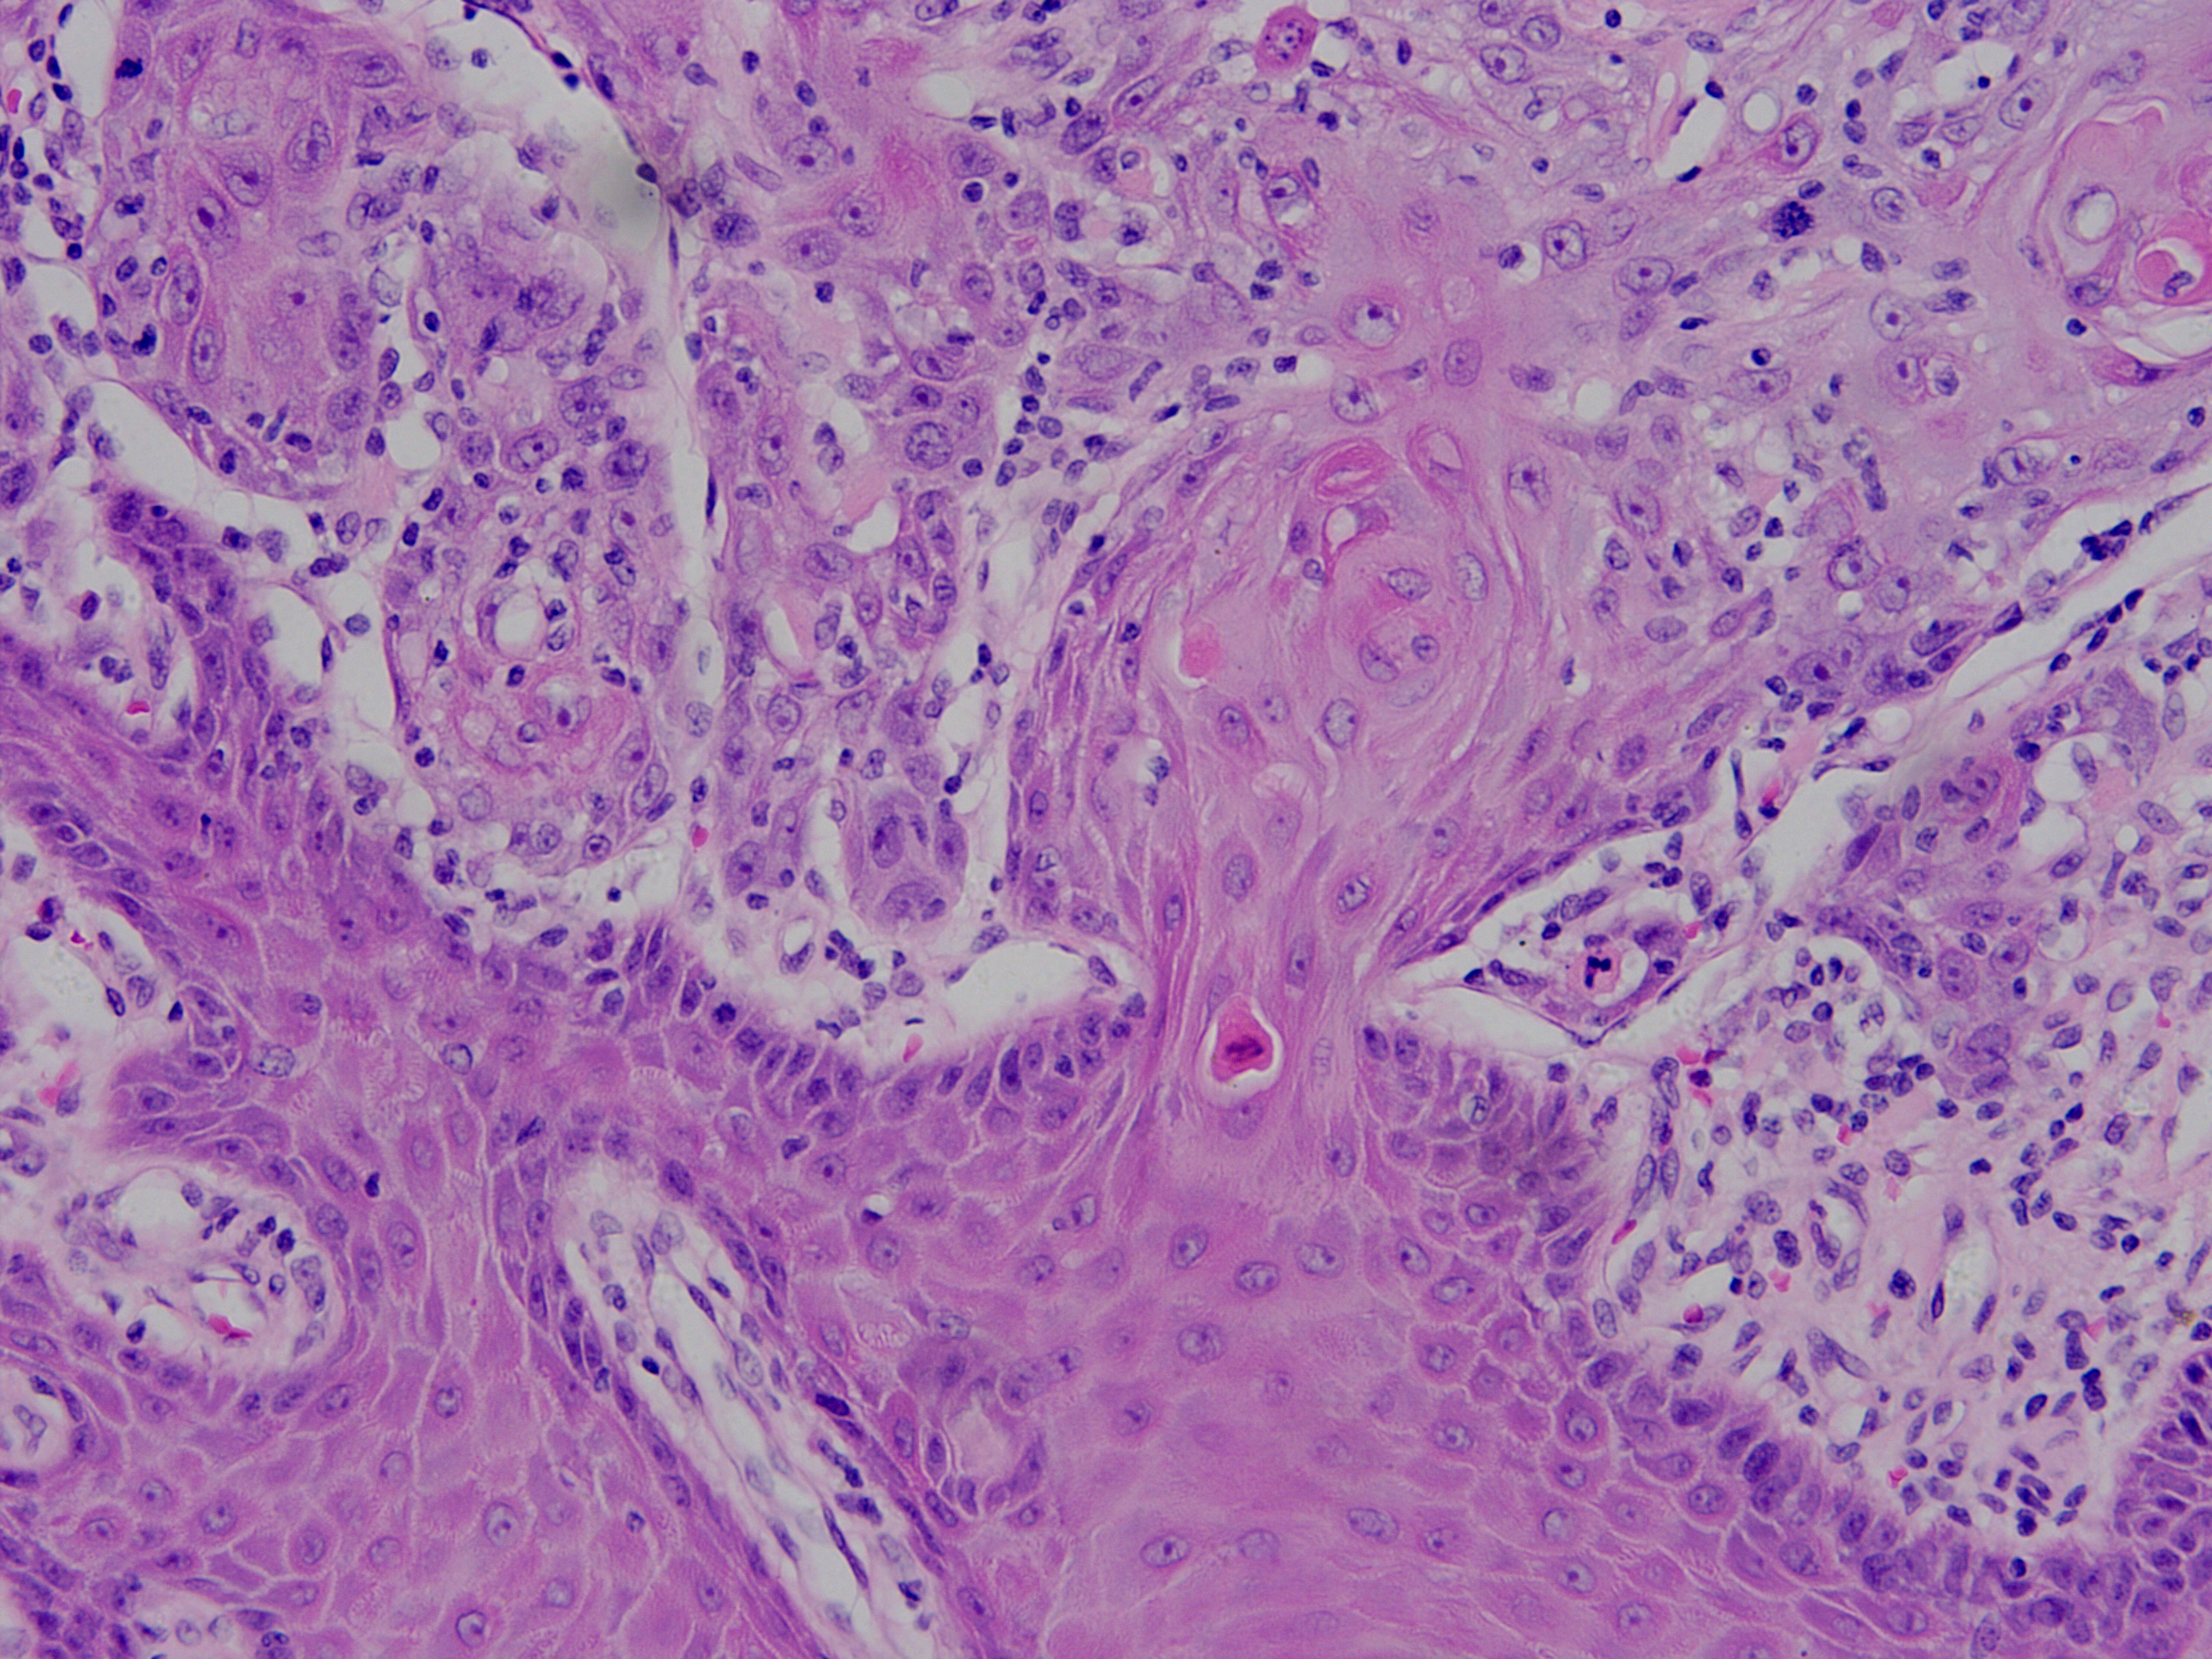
(H&E, total magnification 200×)
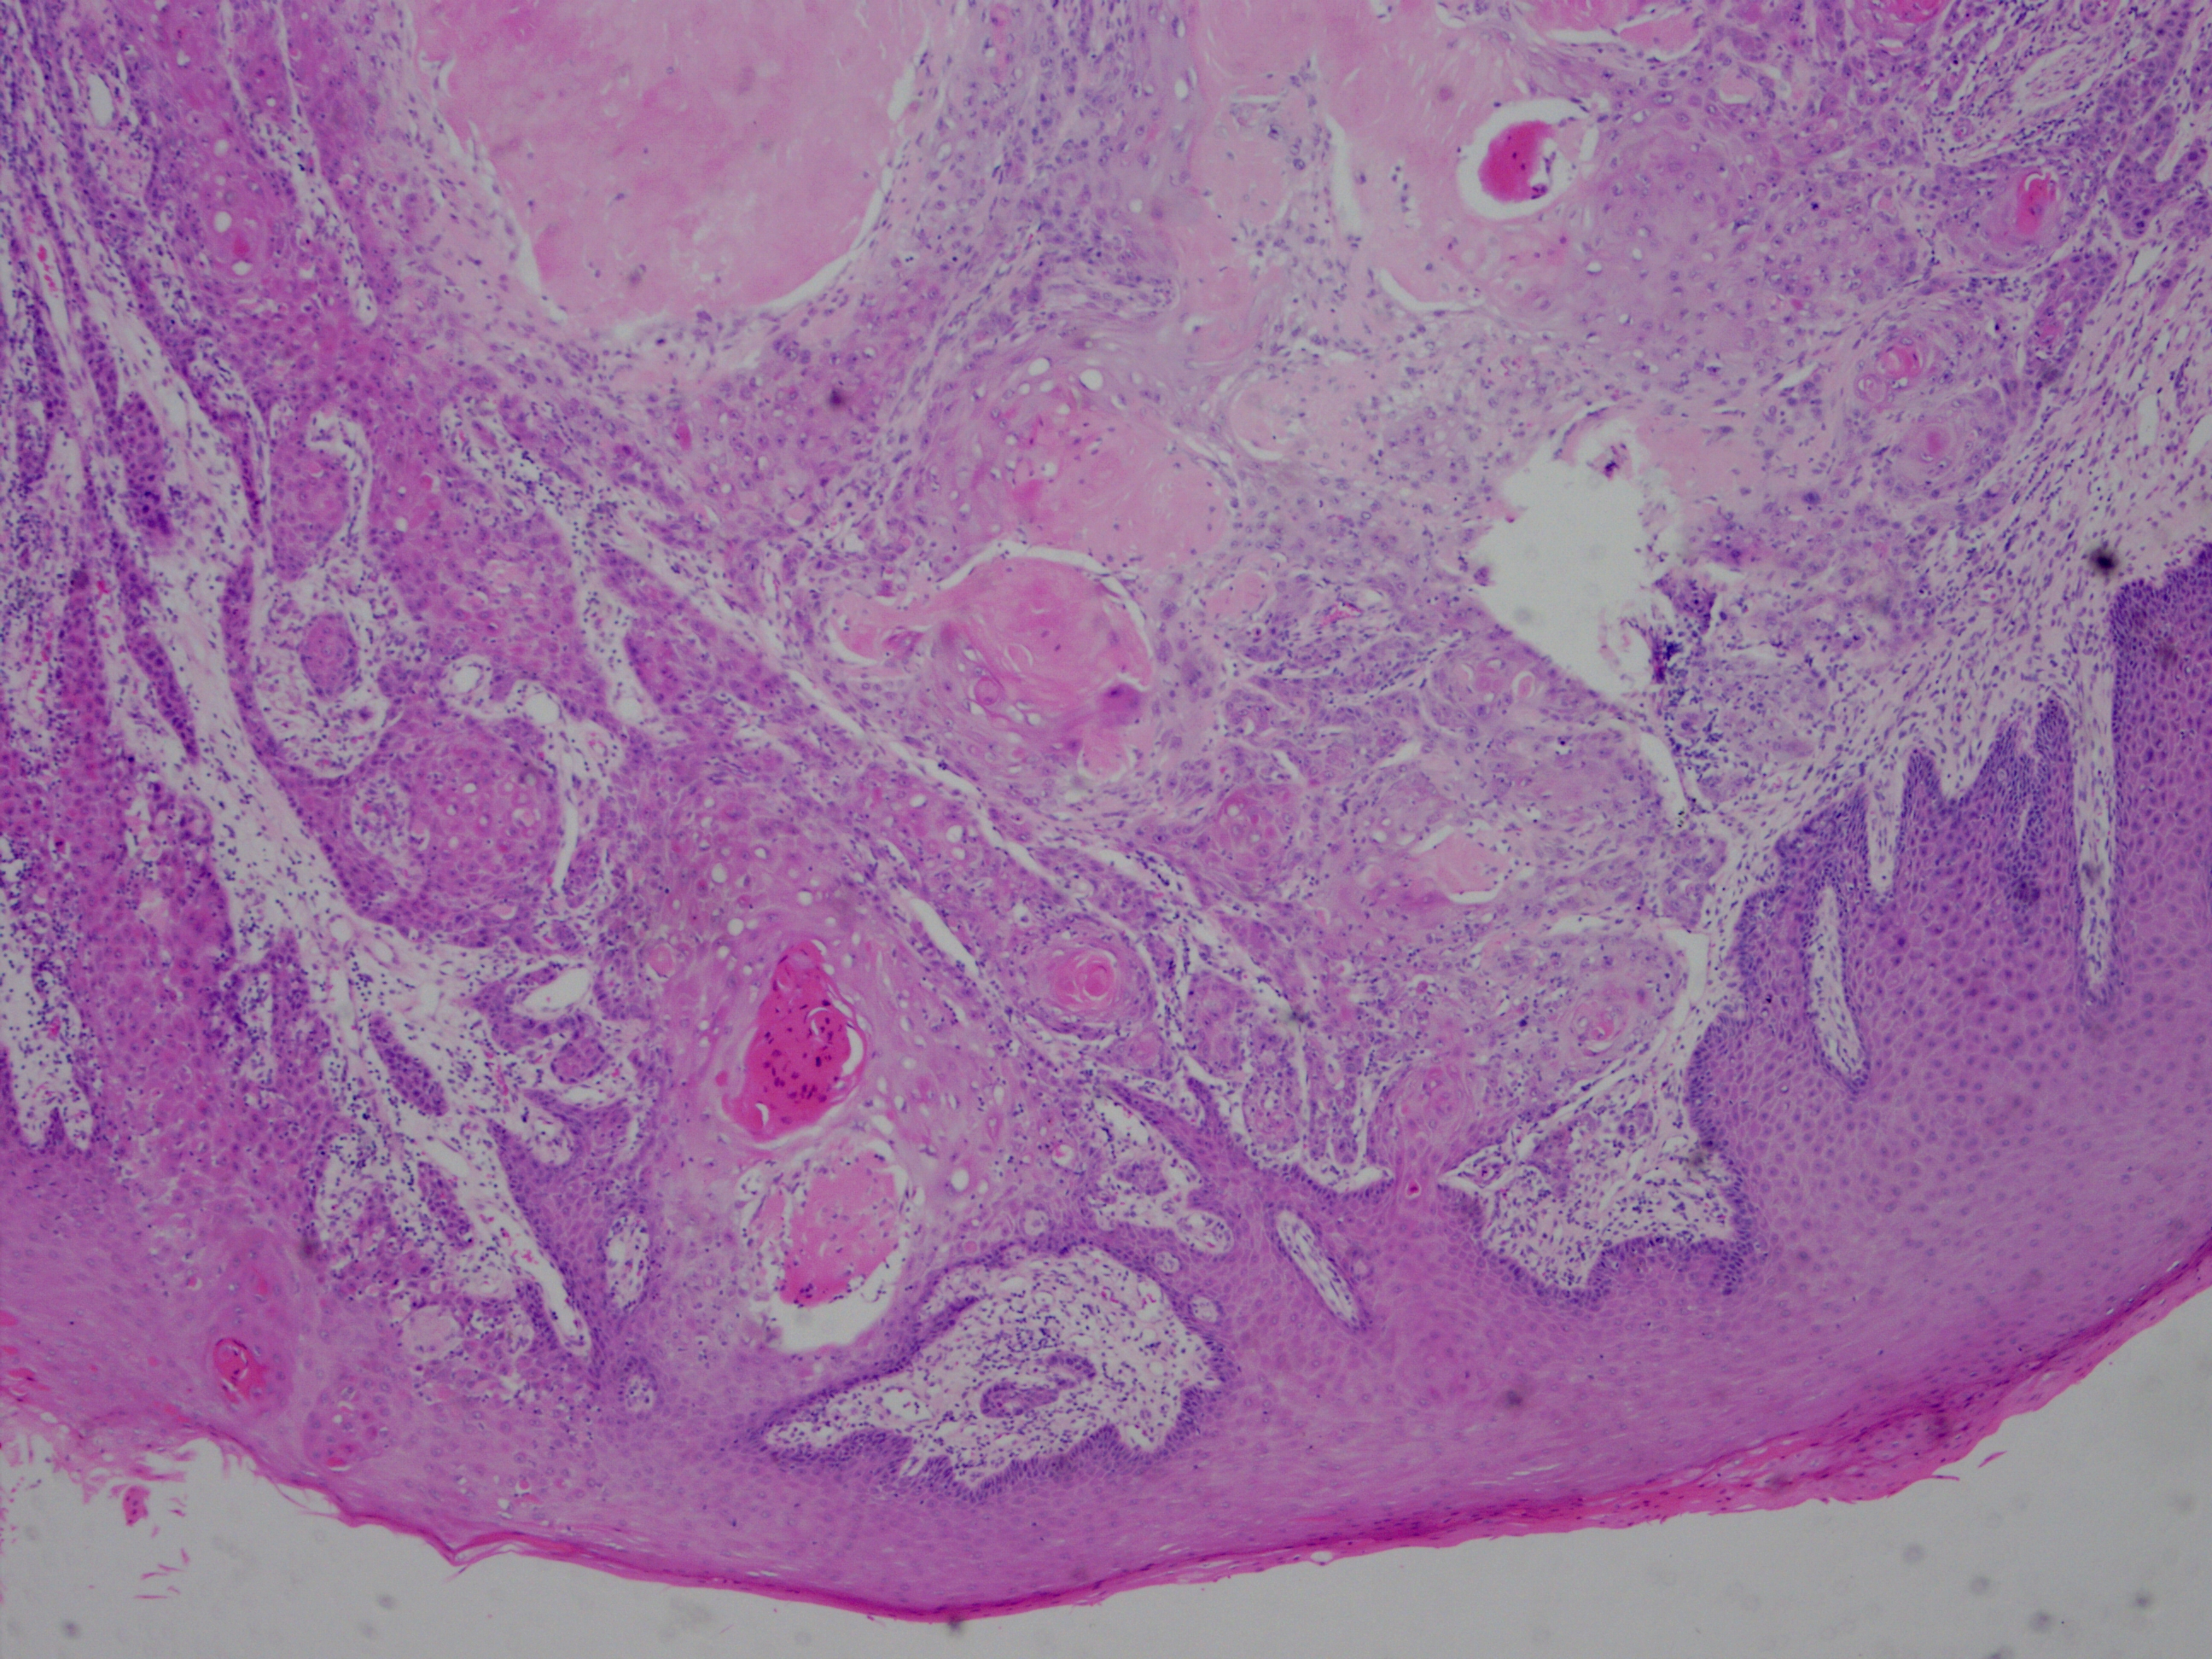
(H&E, total magnification 40×)
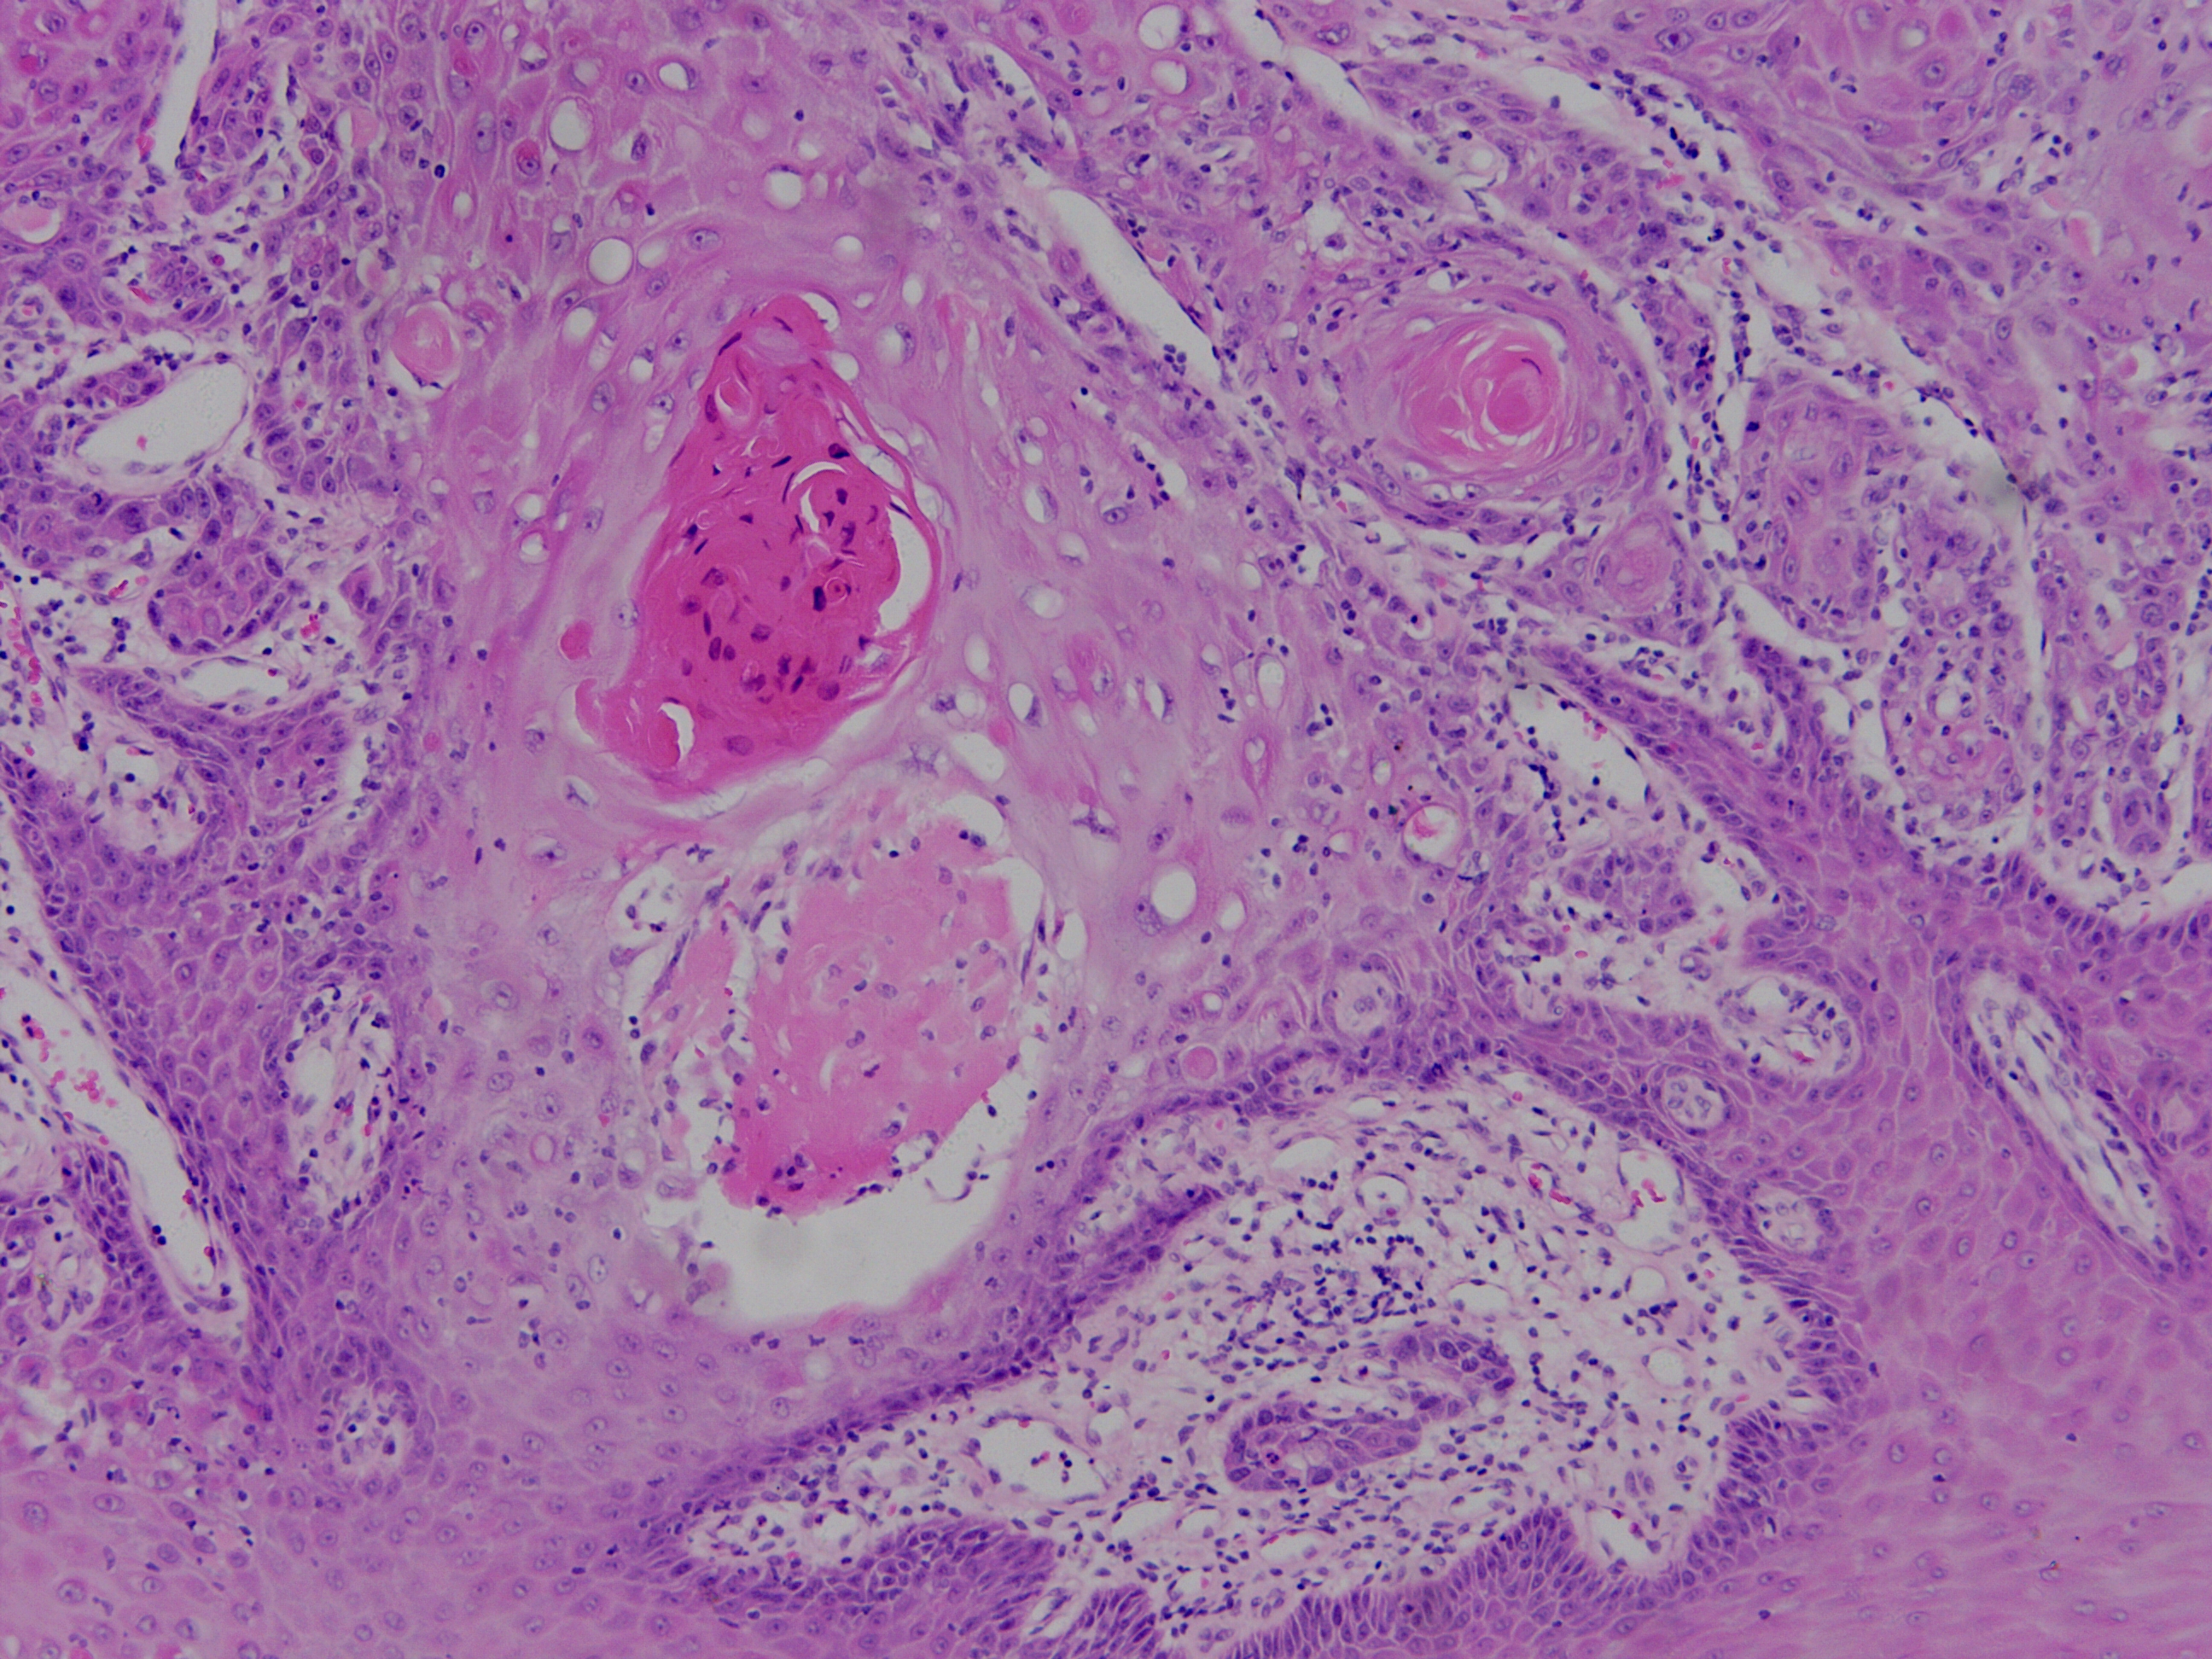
(H&E, total magnification 100×)
Paraffin section from the tongue, H&E: three microscope photos from the tumor.
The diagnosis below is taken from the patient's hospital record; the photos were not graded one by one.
The diagnosis is moderately differentiated squamous cell carcinoma of the tongue.